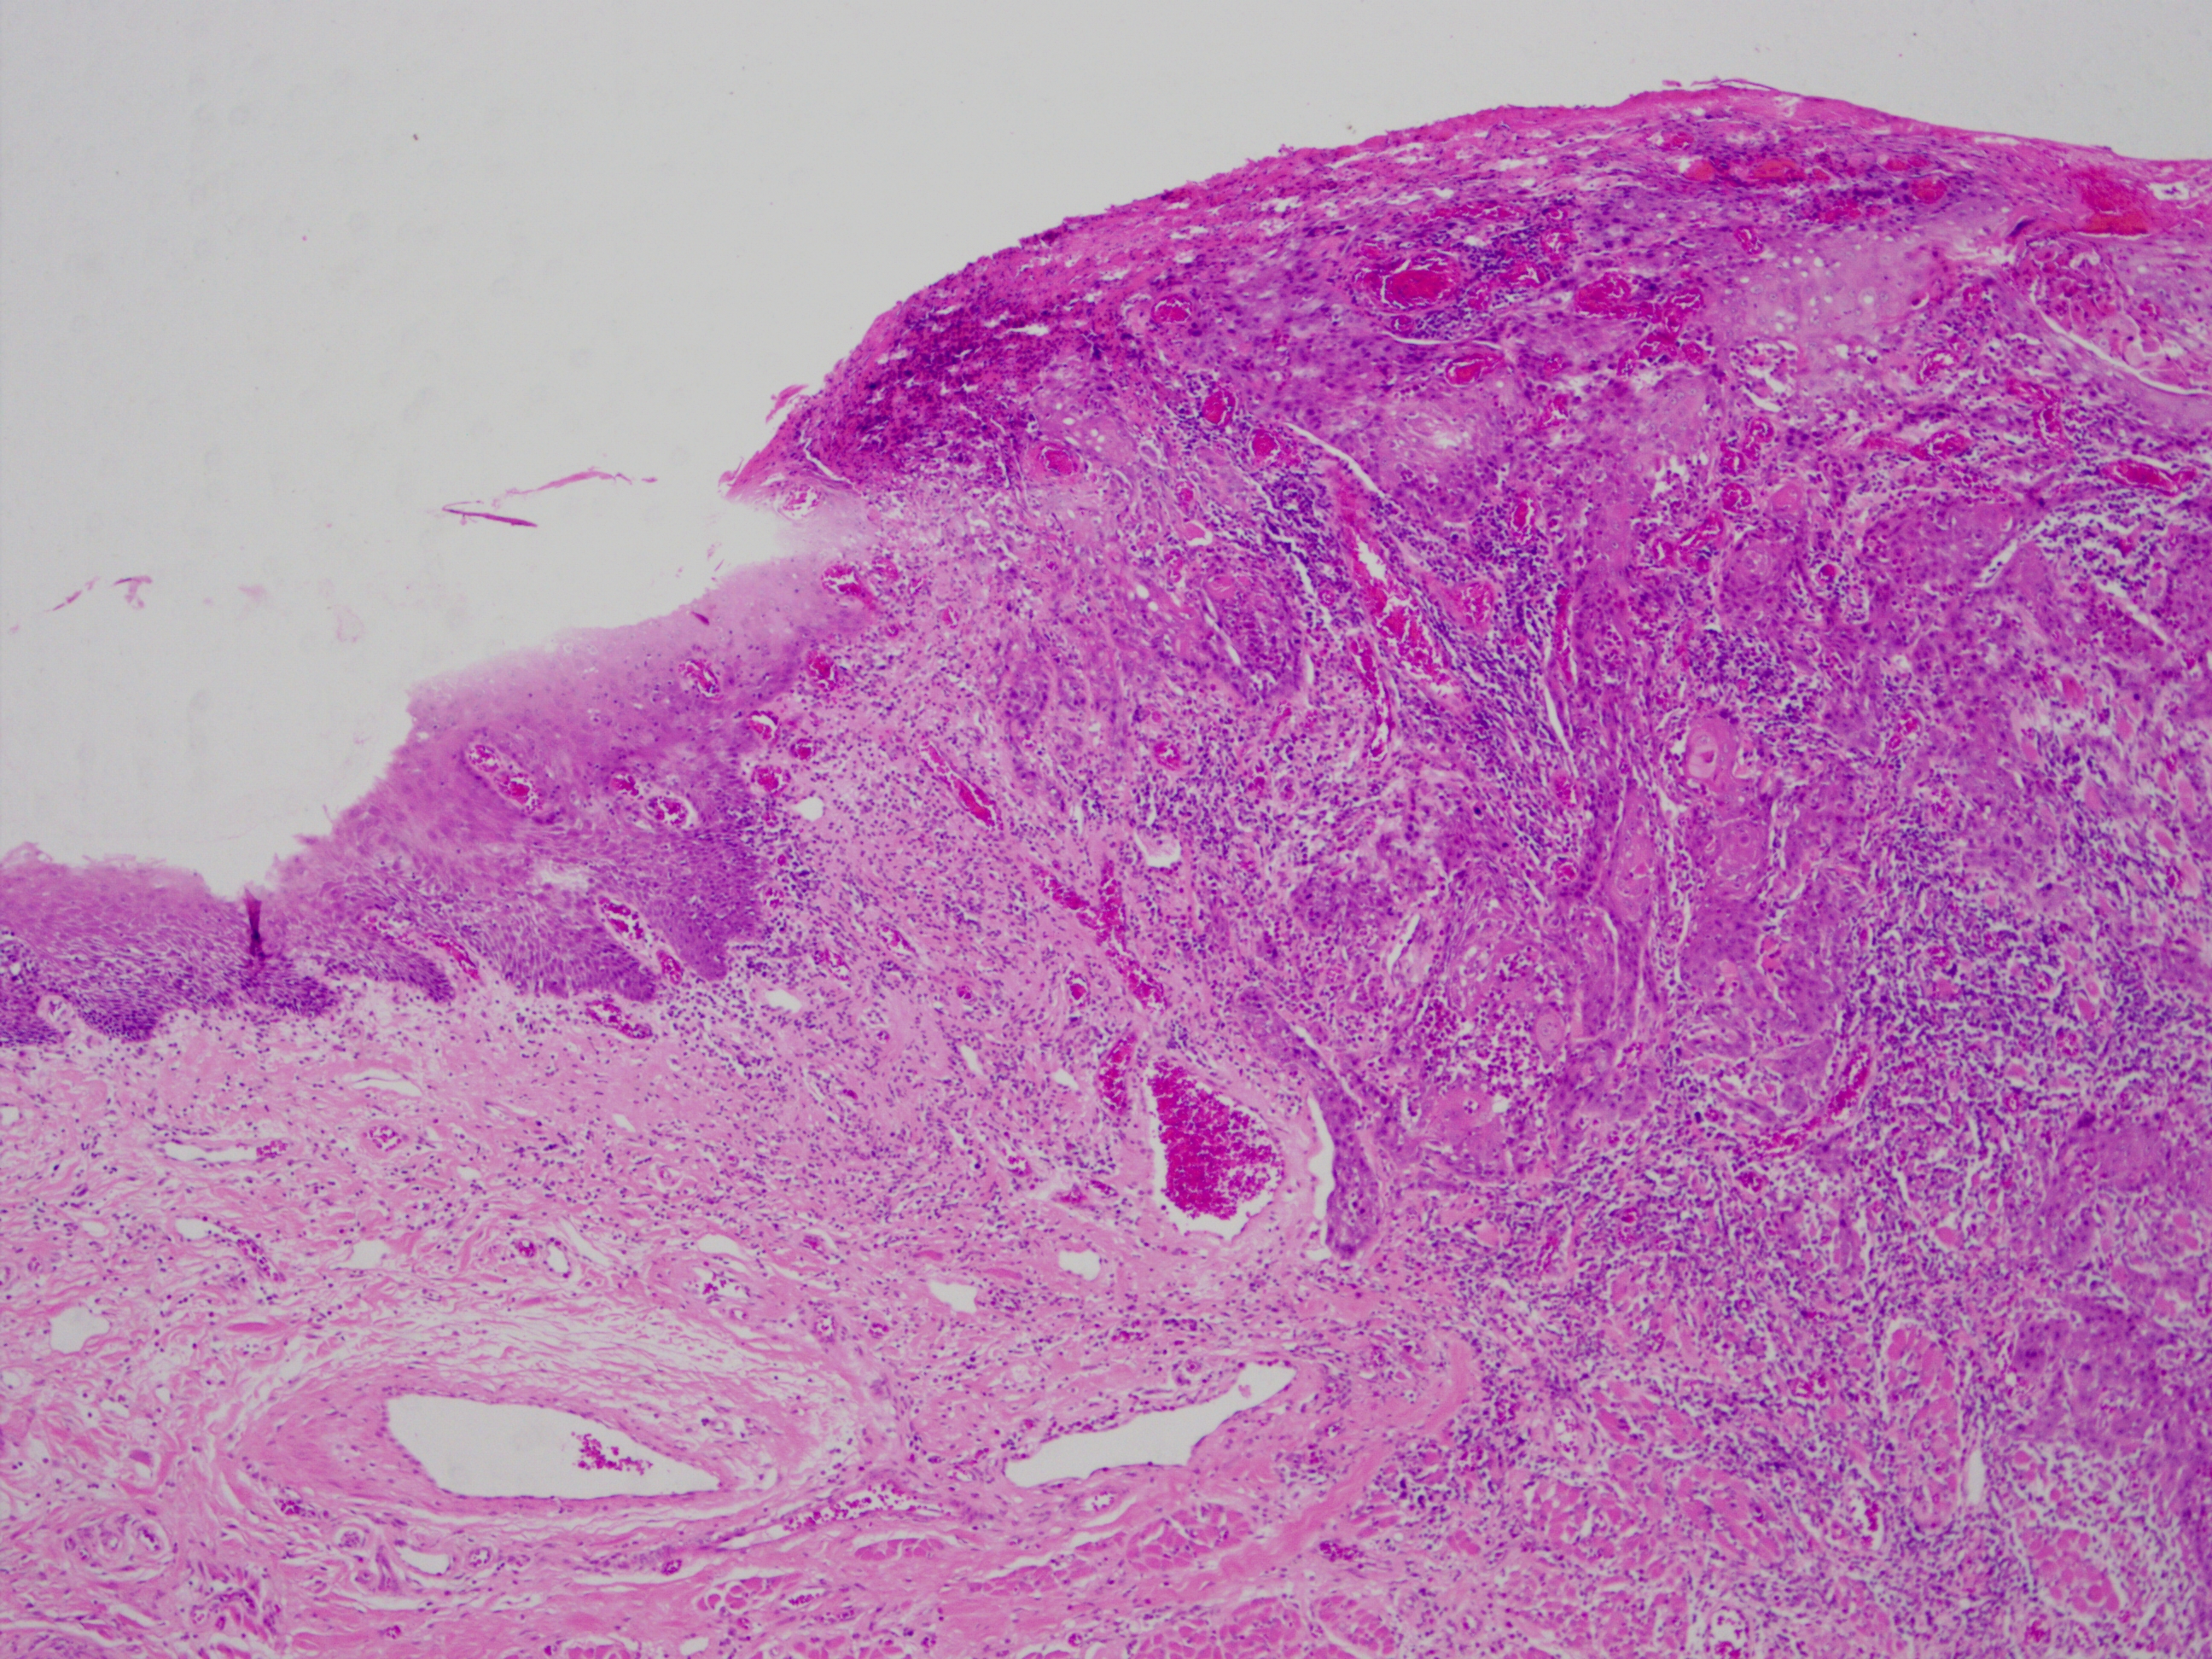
Figure 1. H&E, original magnification x40.
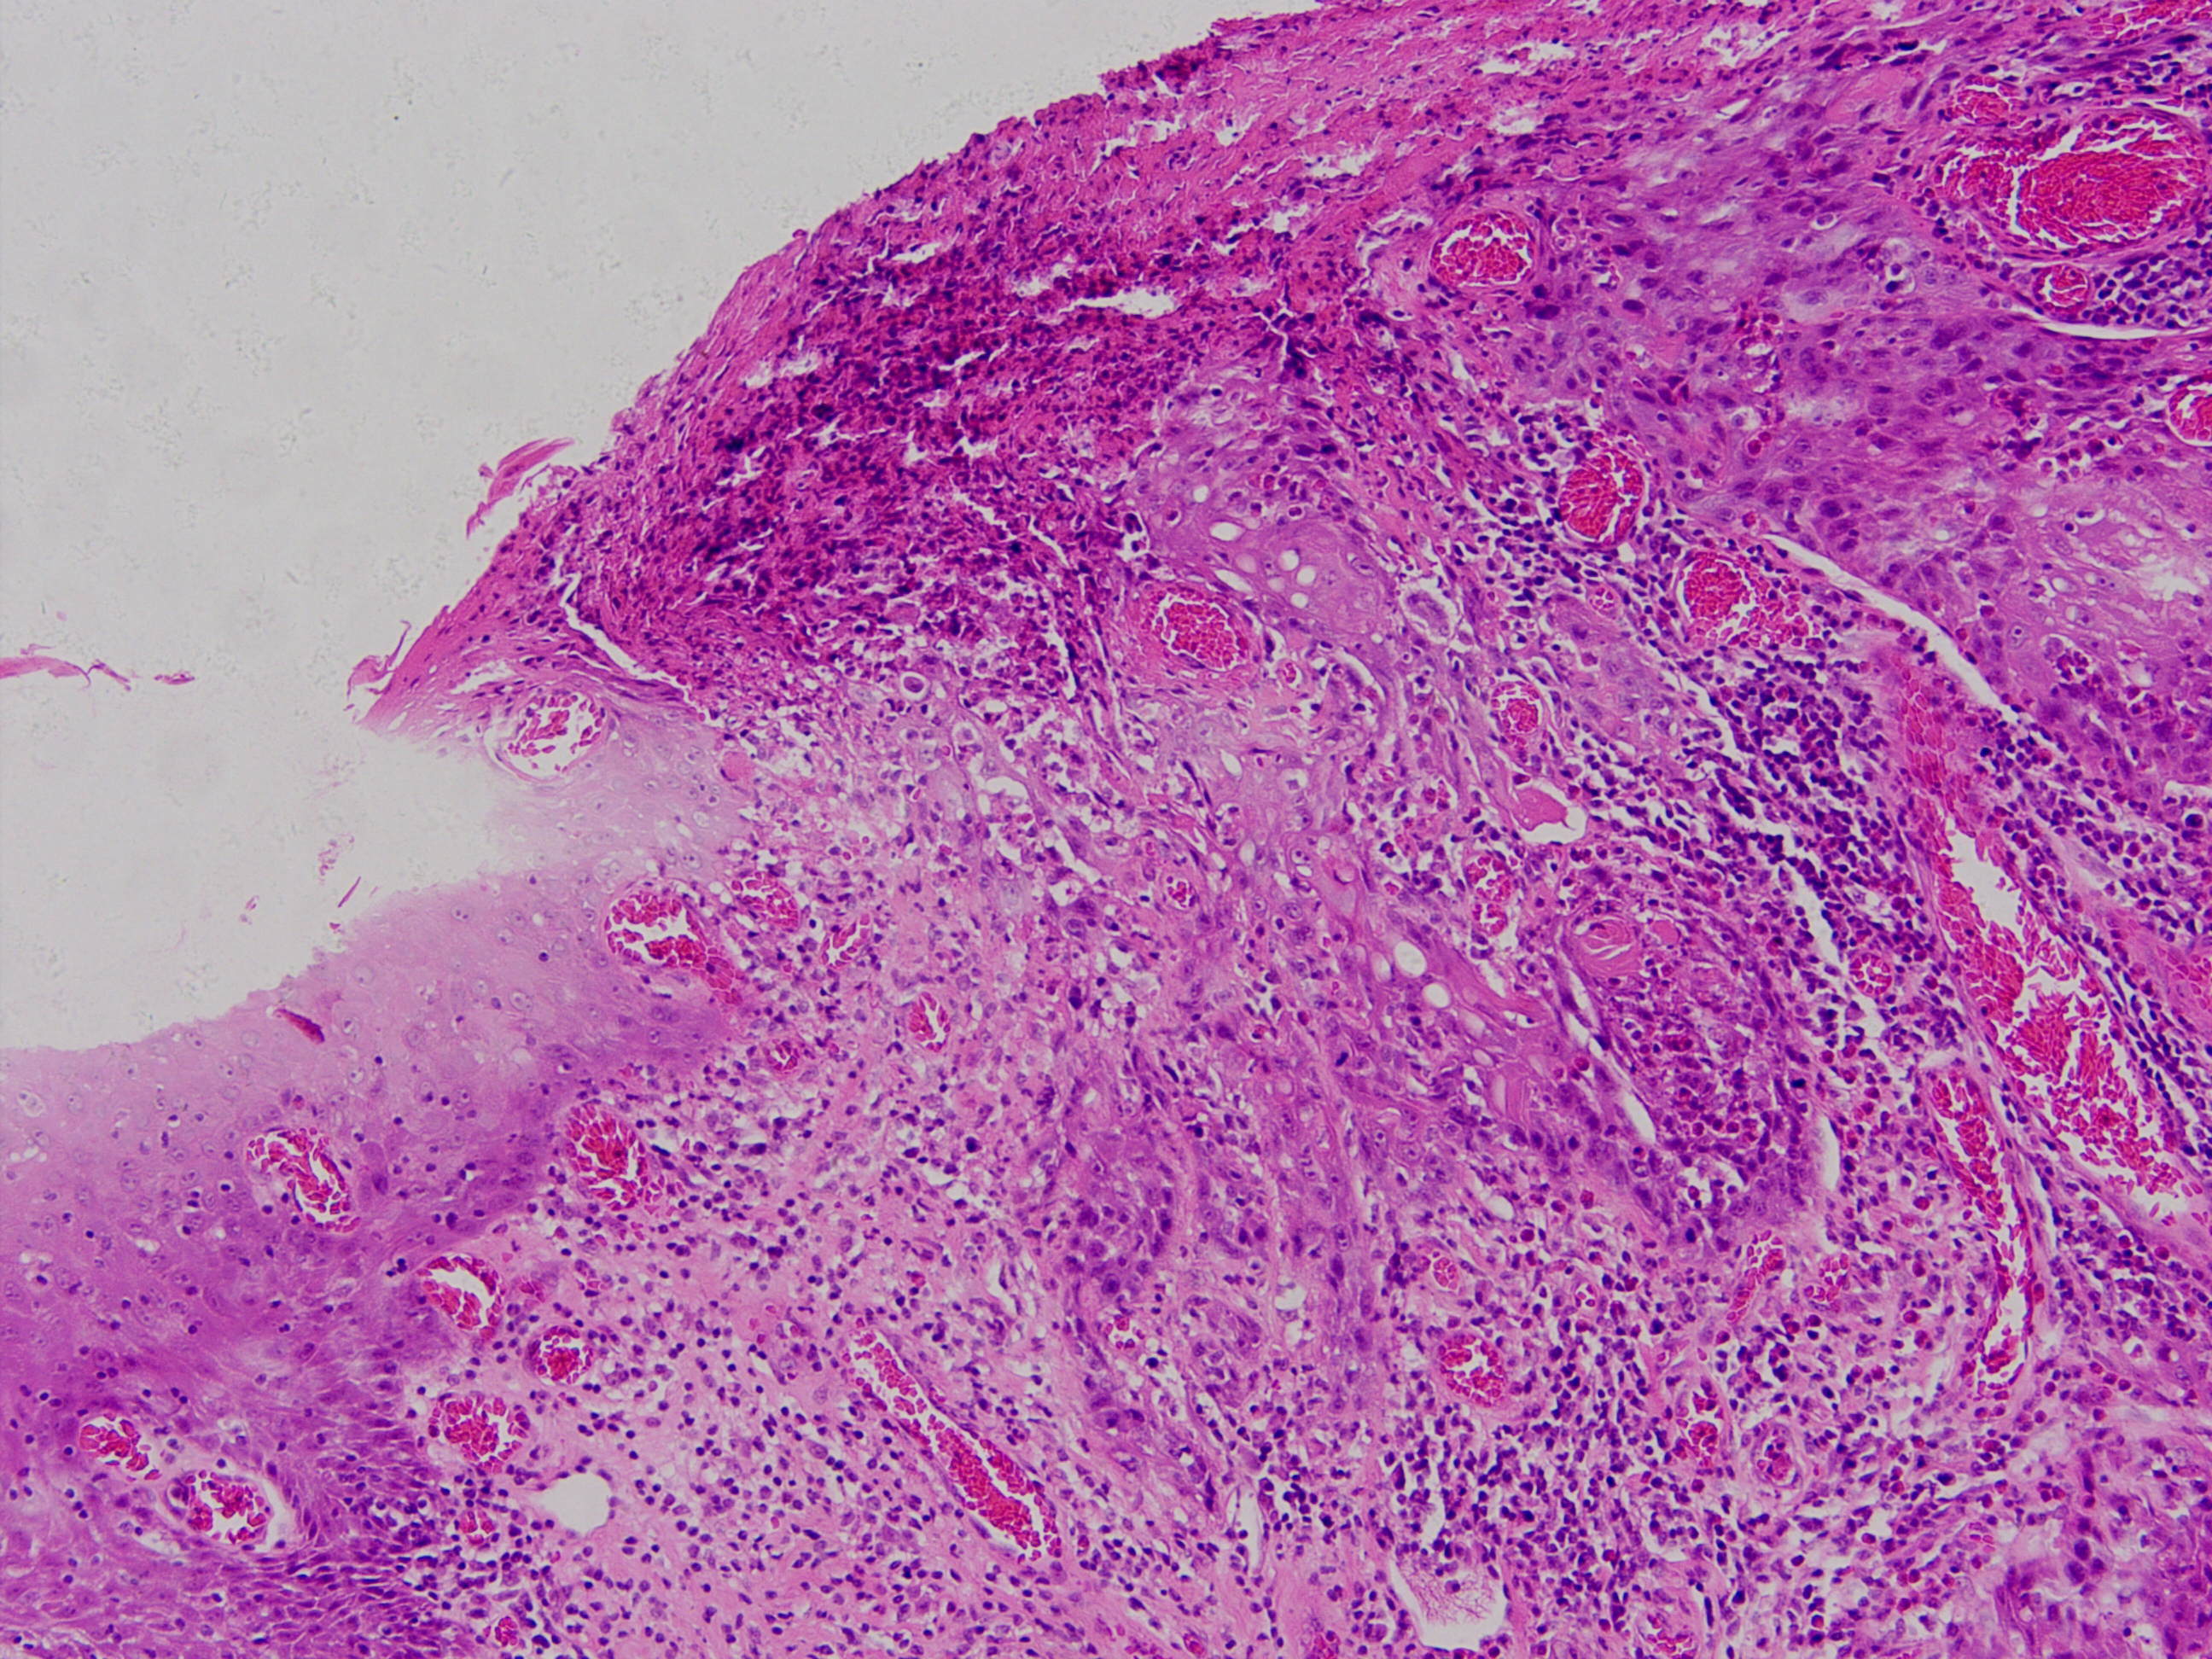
Figure 2. H&E, original magnification x100.
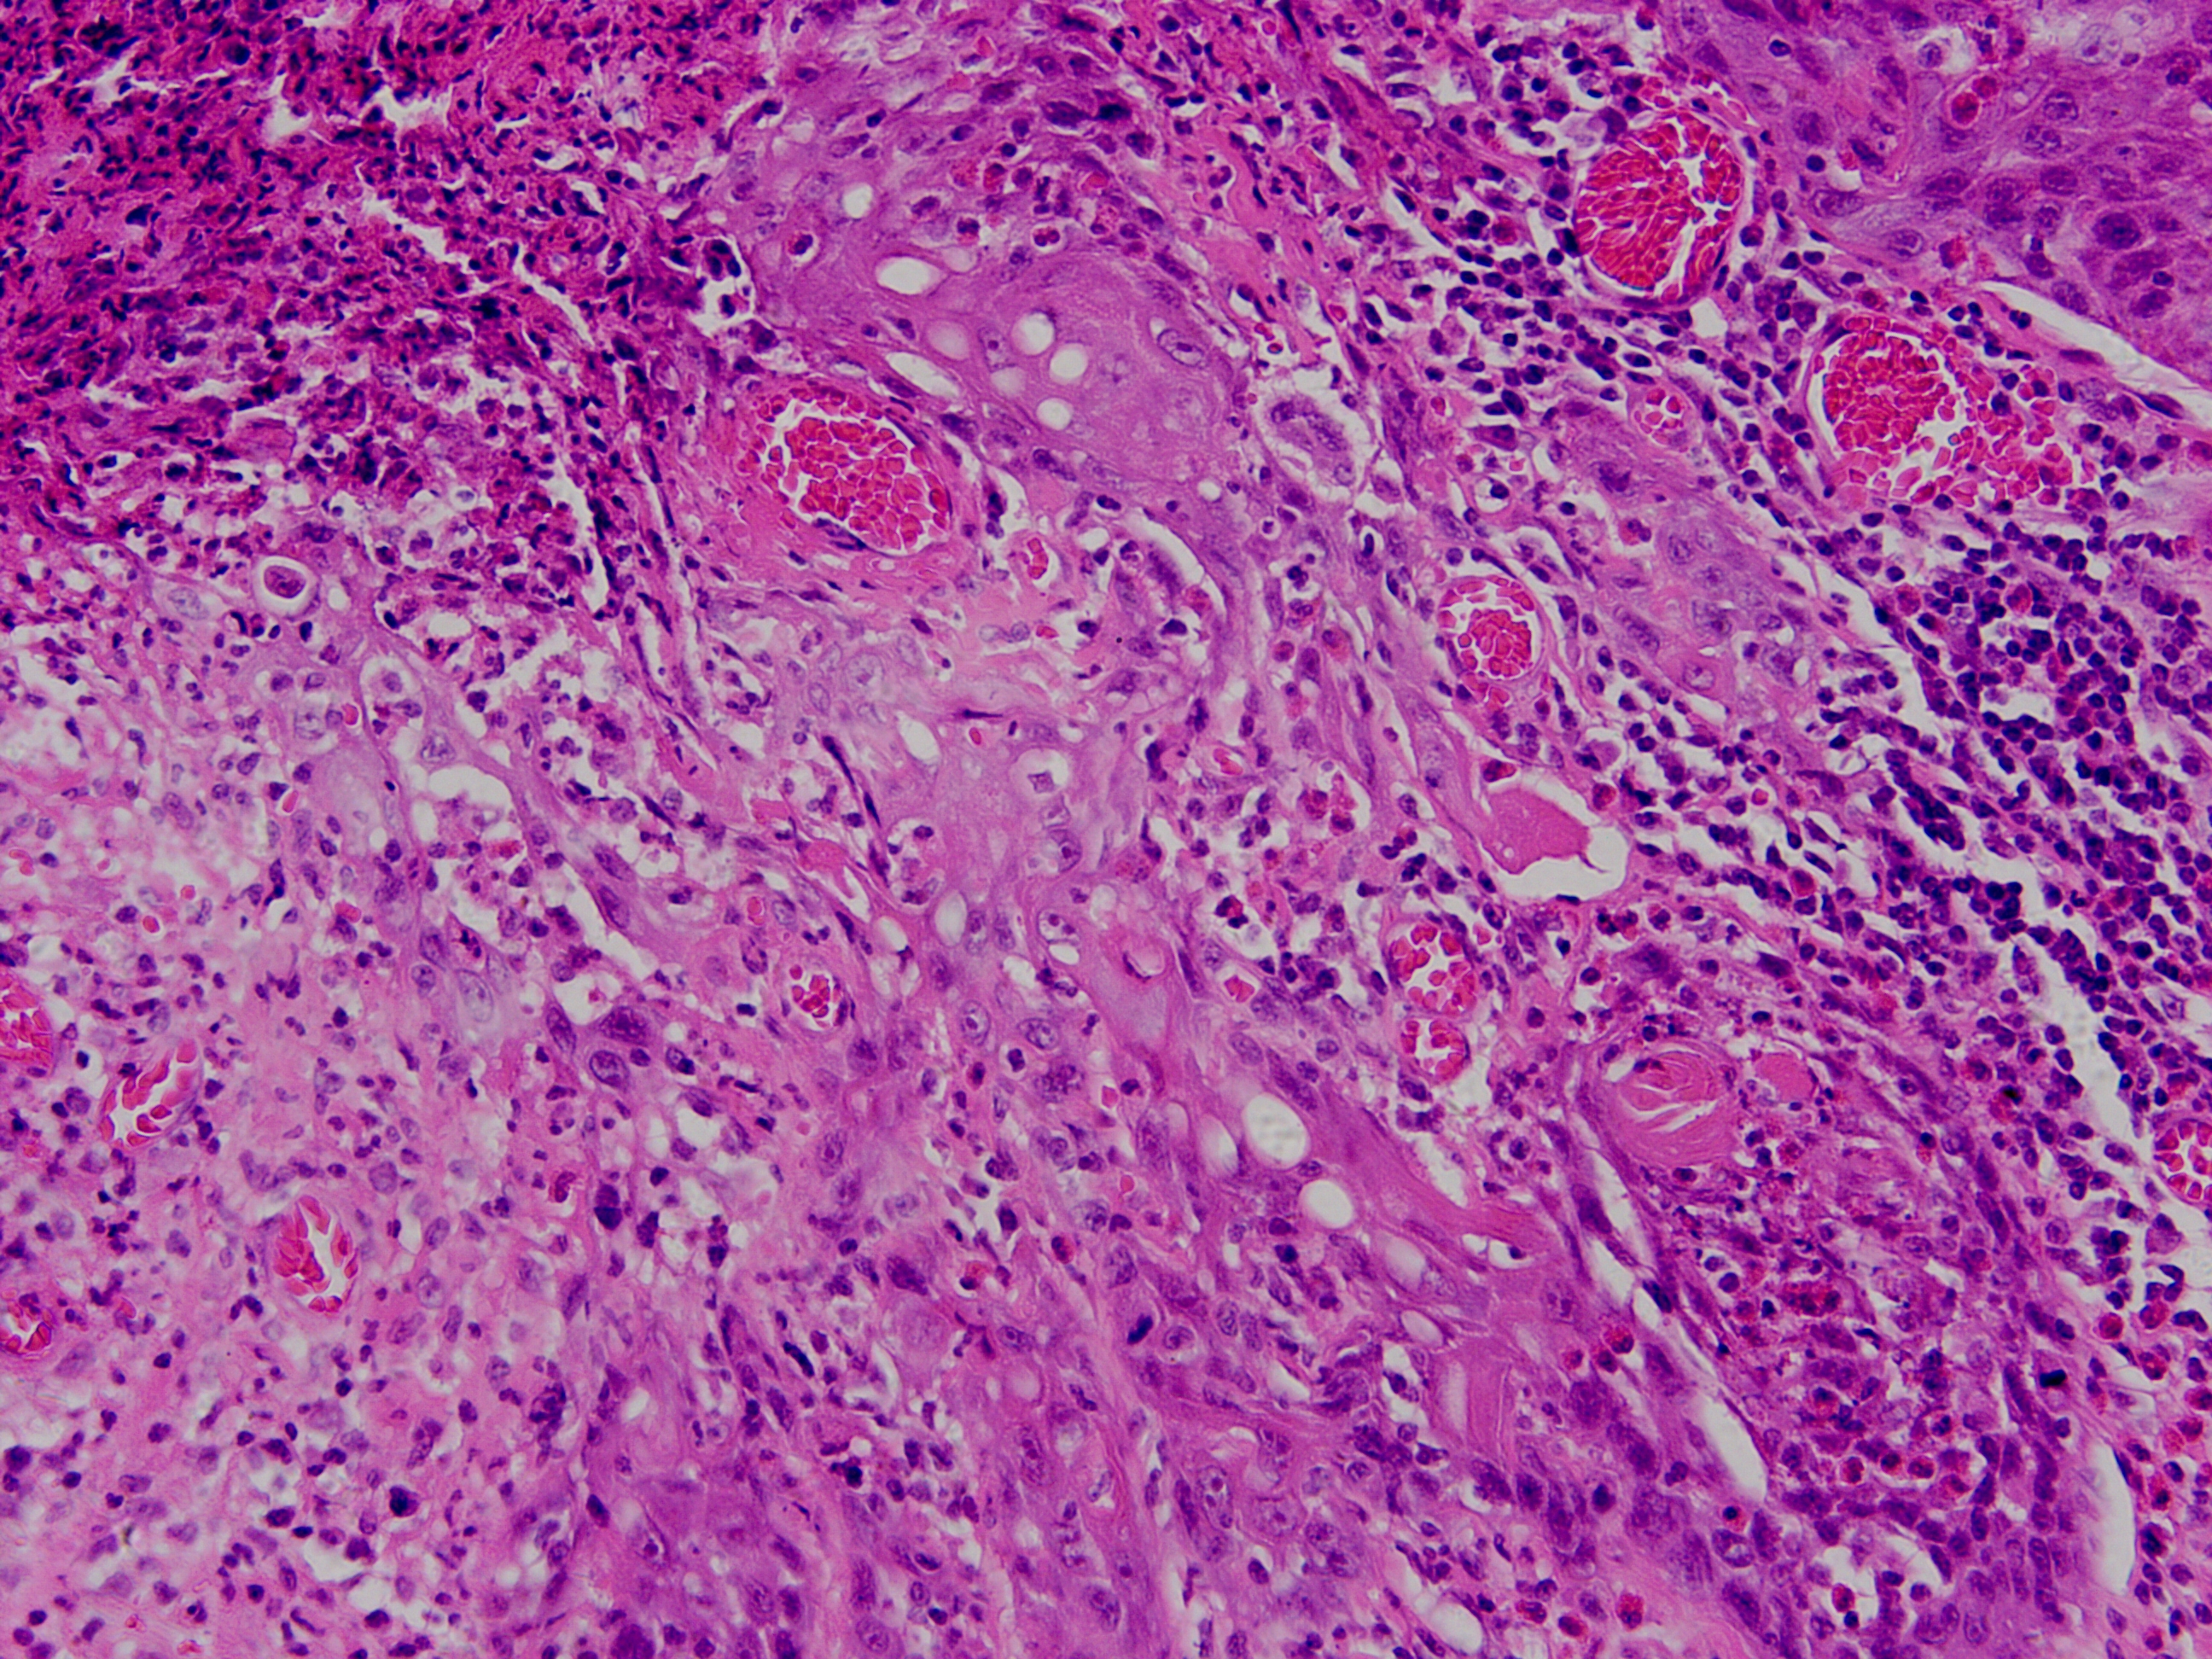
Figure 3. H&E, original magnification x200.
Hematoxylin and eosin section from the tongue, with the tumor photographed through the microscope.
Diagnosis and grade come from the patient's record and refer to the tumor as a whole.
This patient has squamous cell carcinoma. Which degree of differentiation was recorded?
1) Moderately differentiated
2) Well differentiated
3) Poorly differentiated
Moderately differentiated (option 1).